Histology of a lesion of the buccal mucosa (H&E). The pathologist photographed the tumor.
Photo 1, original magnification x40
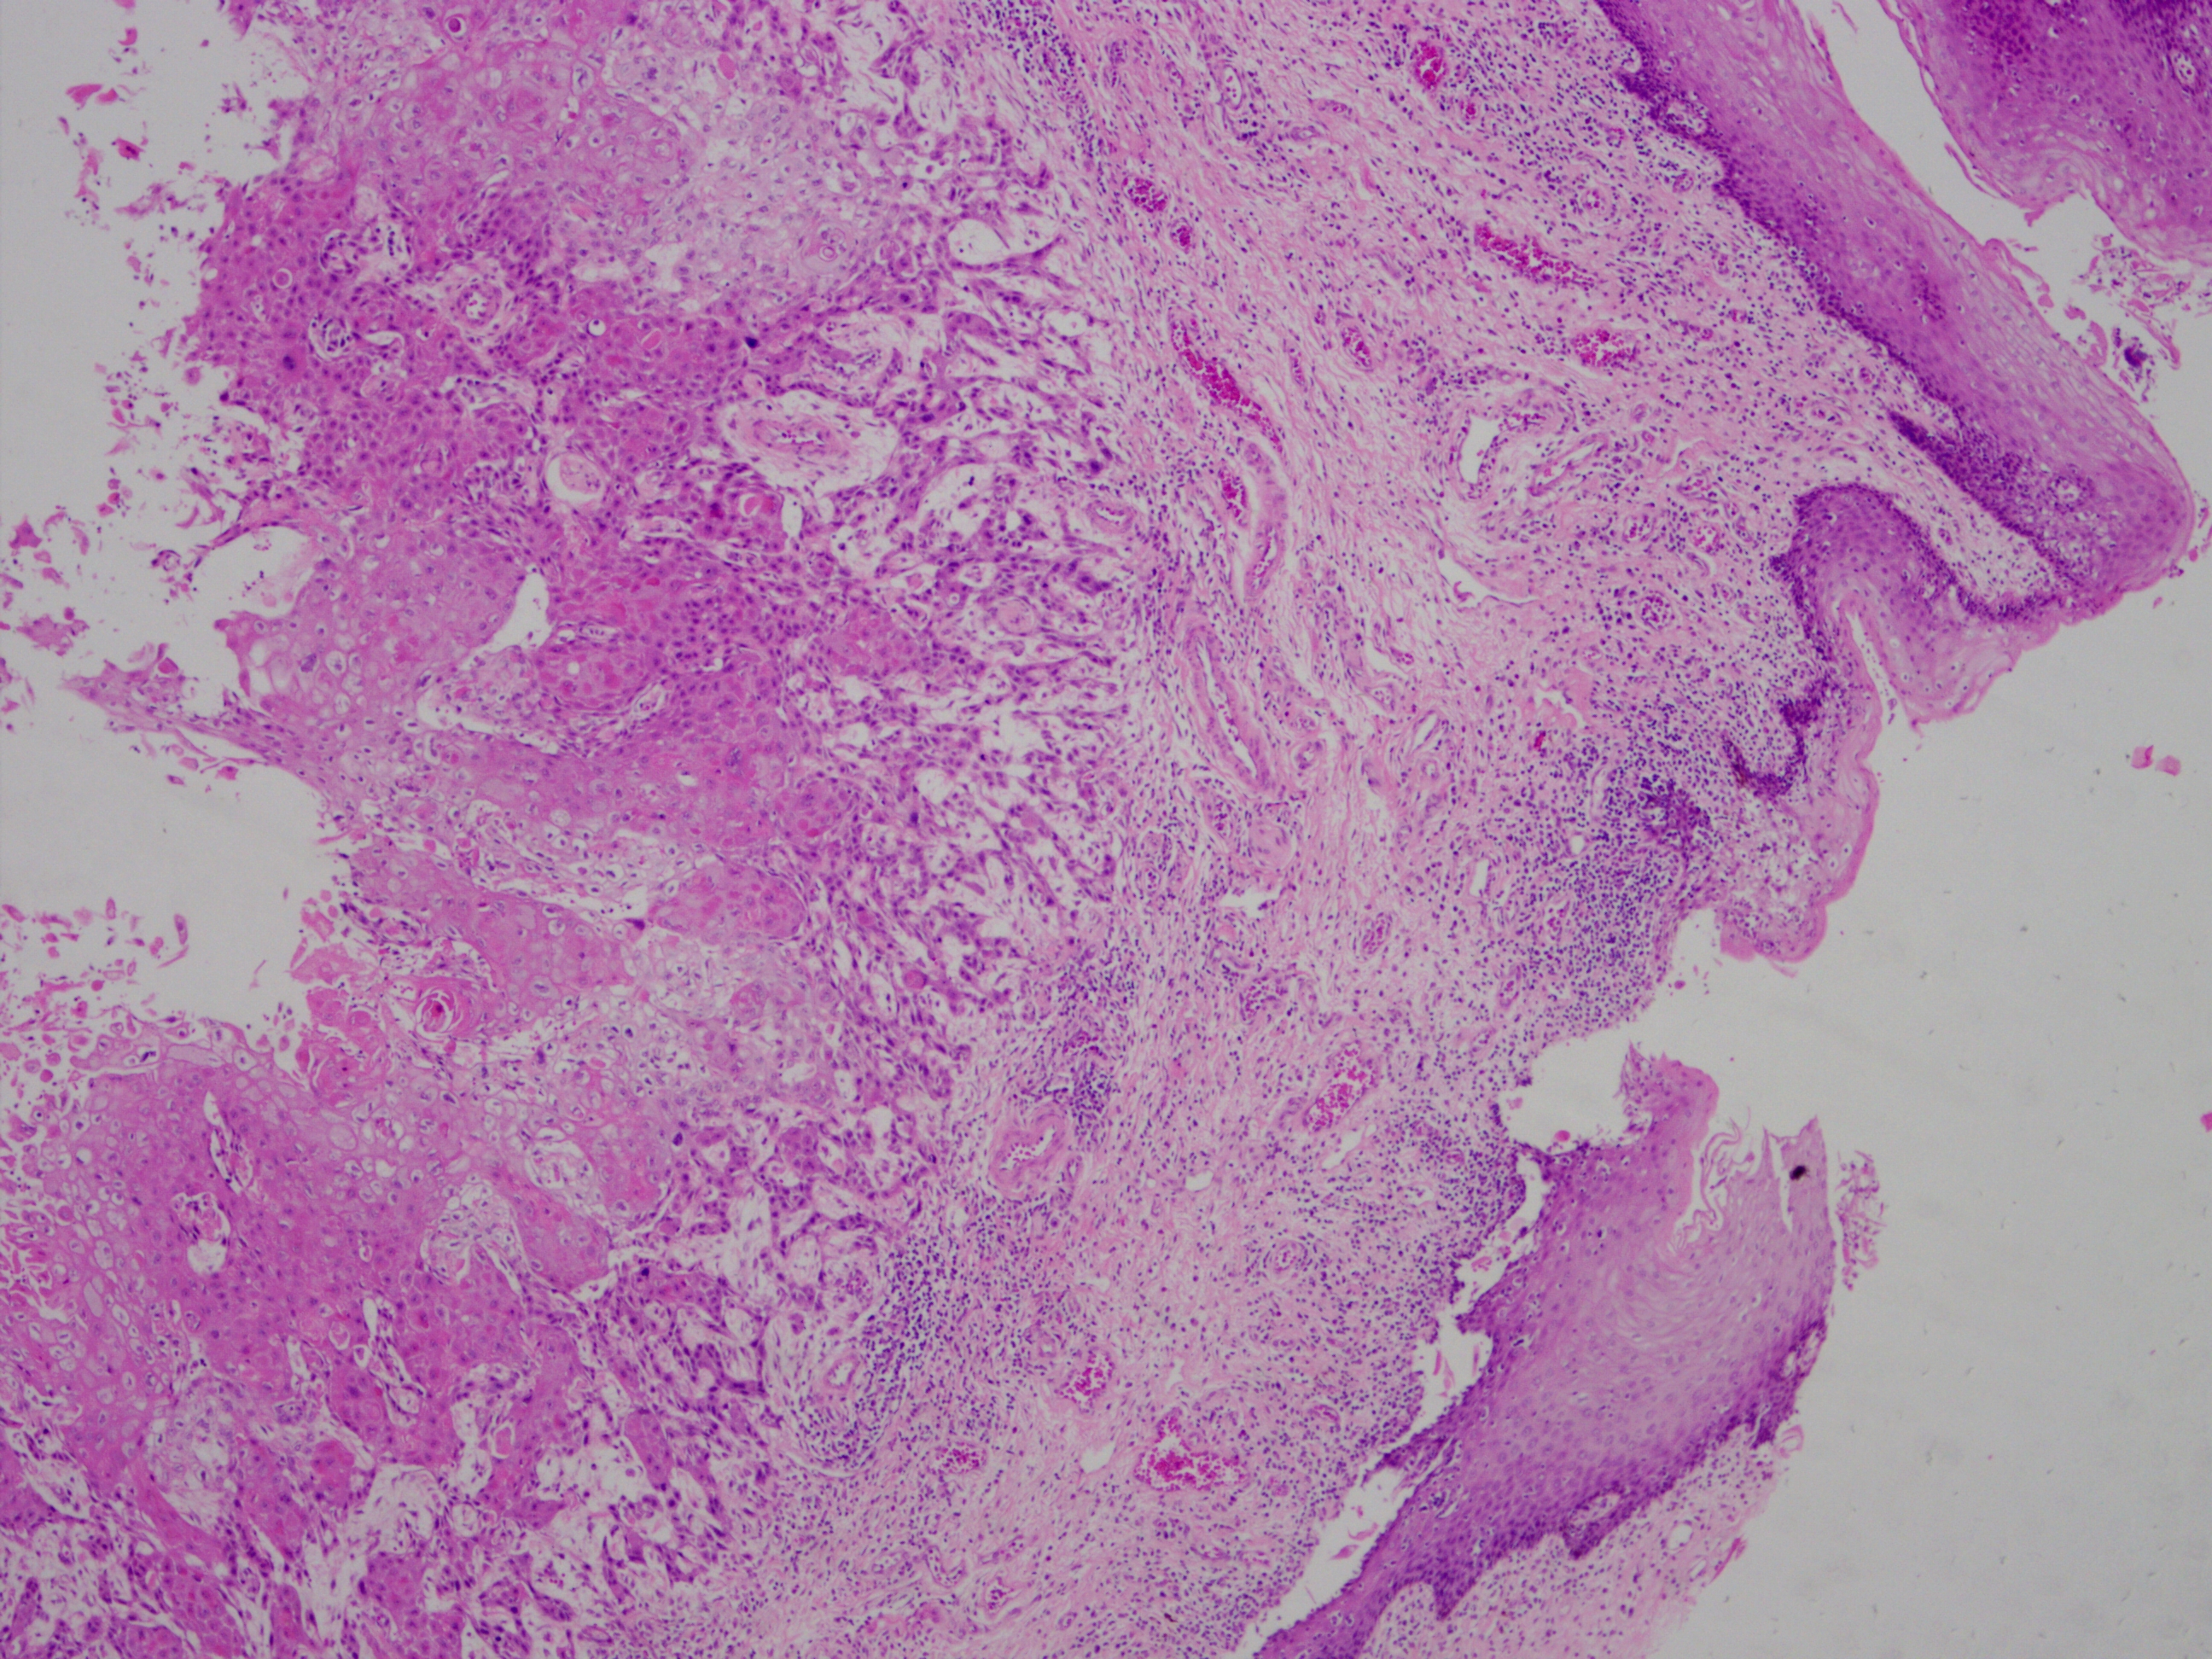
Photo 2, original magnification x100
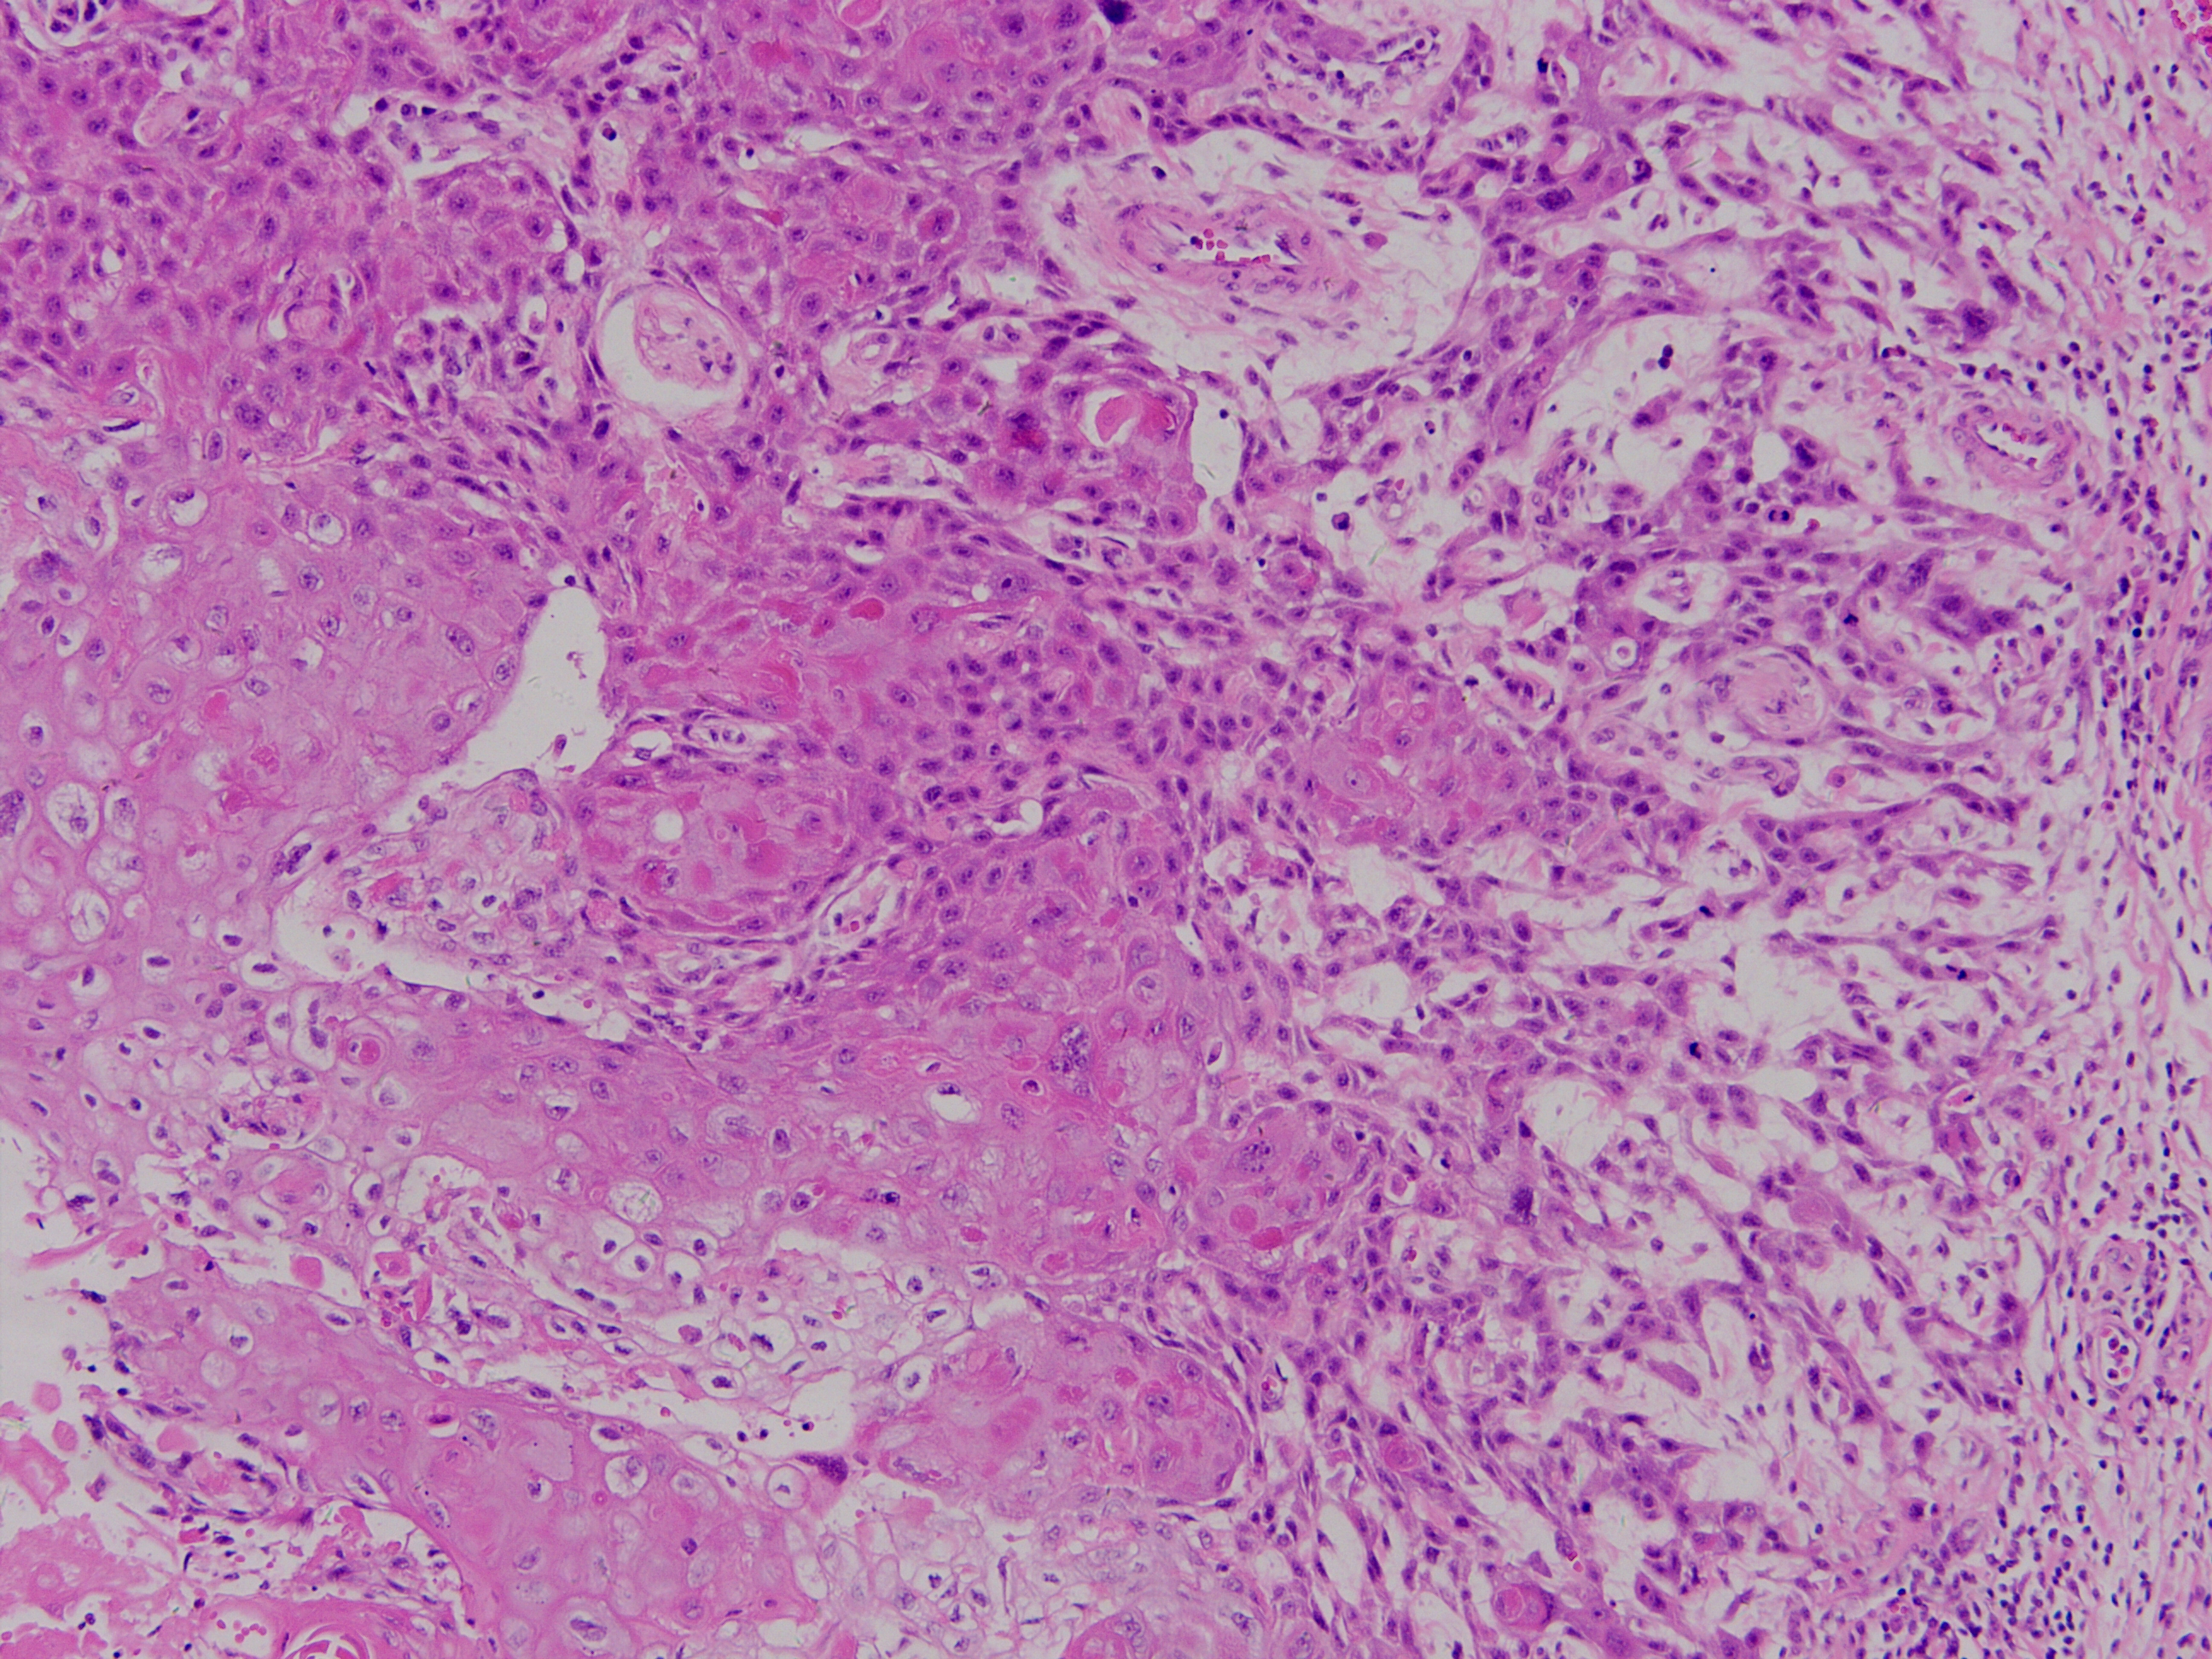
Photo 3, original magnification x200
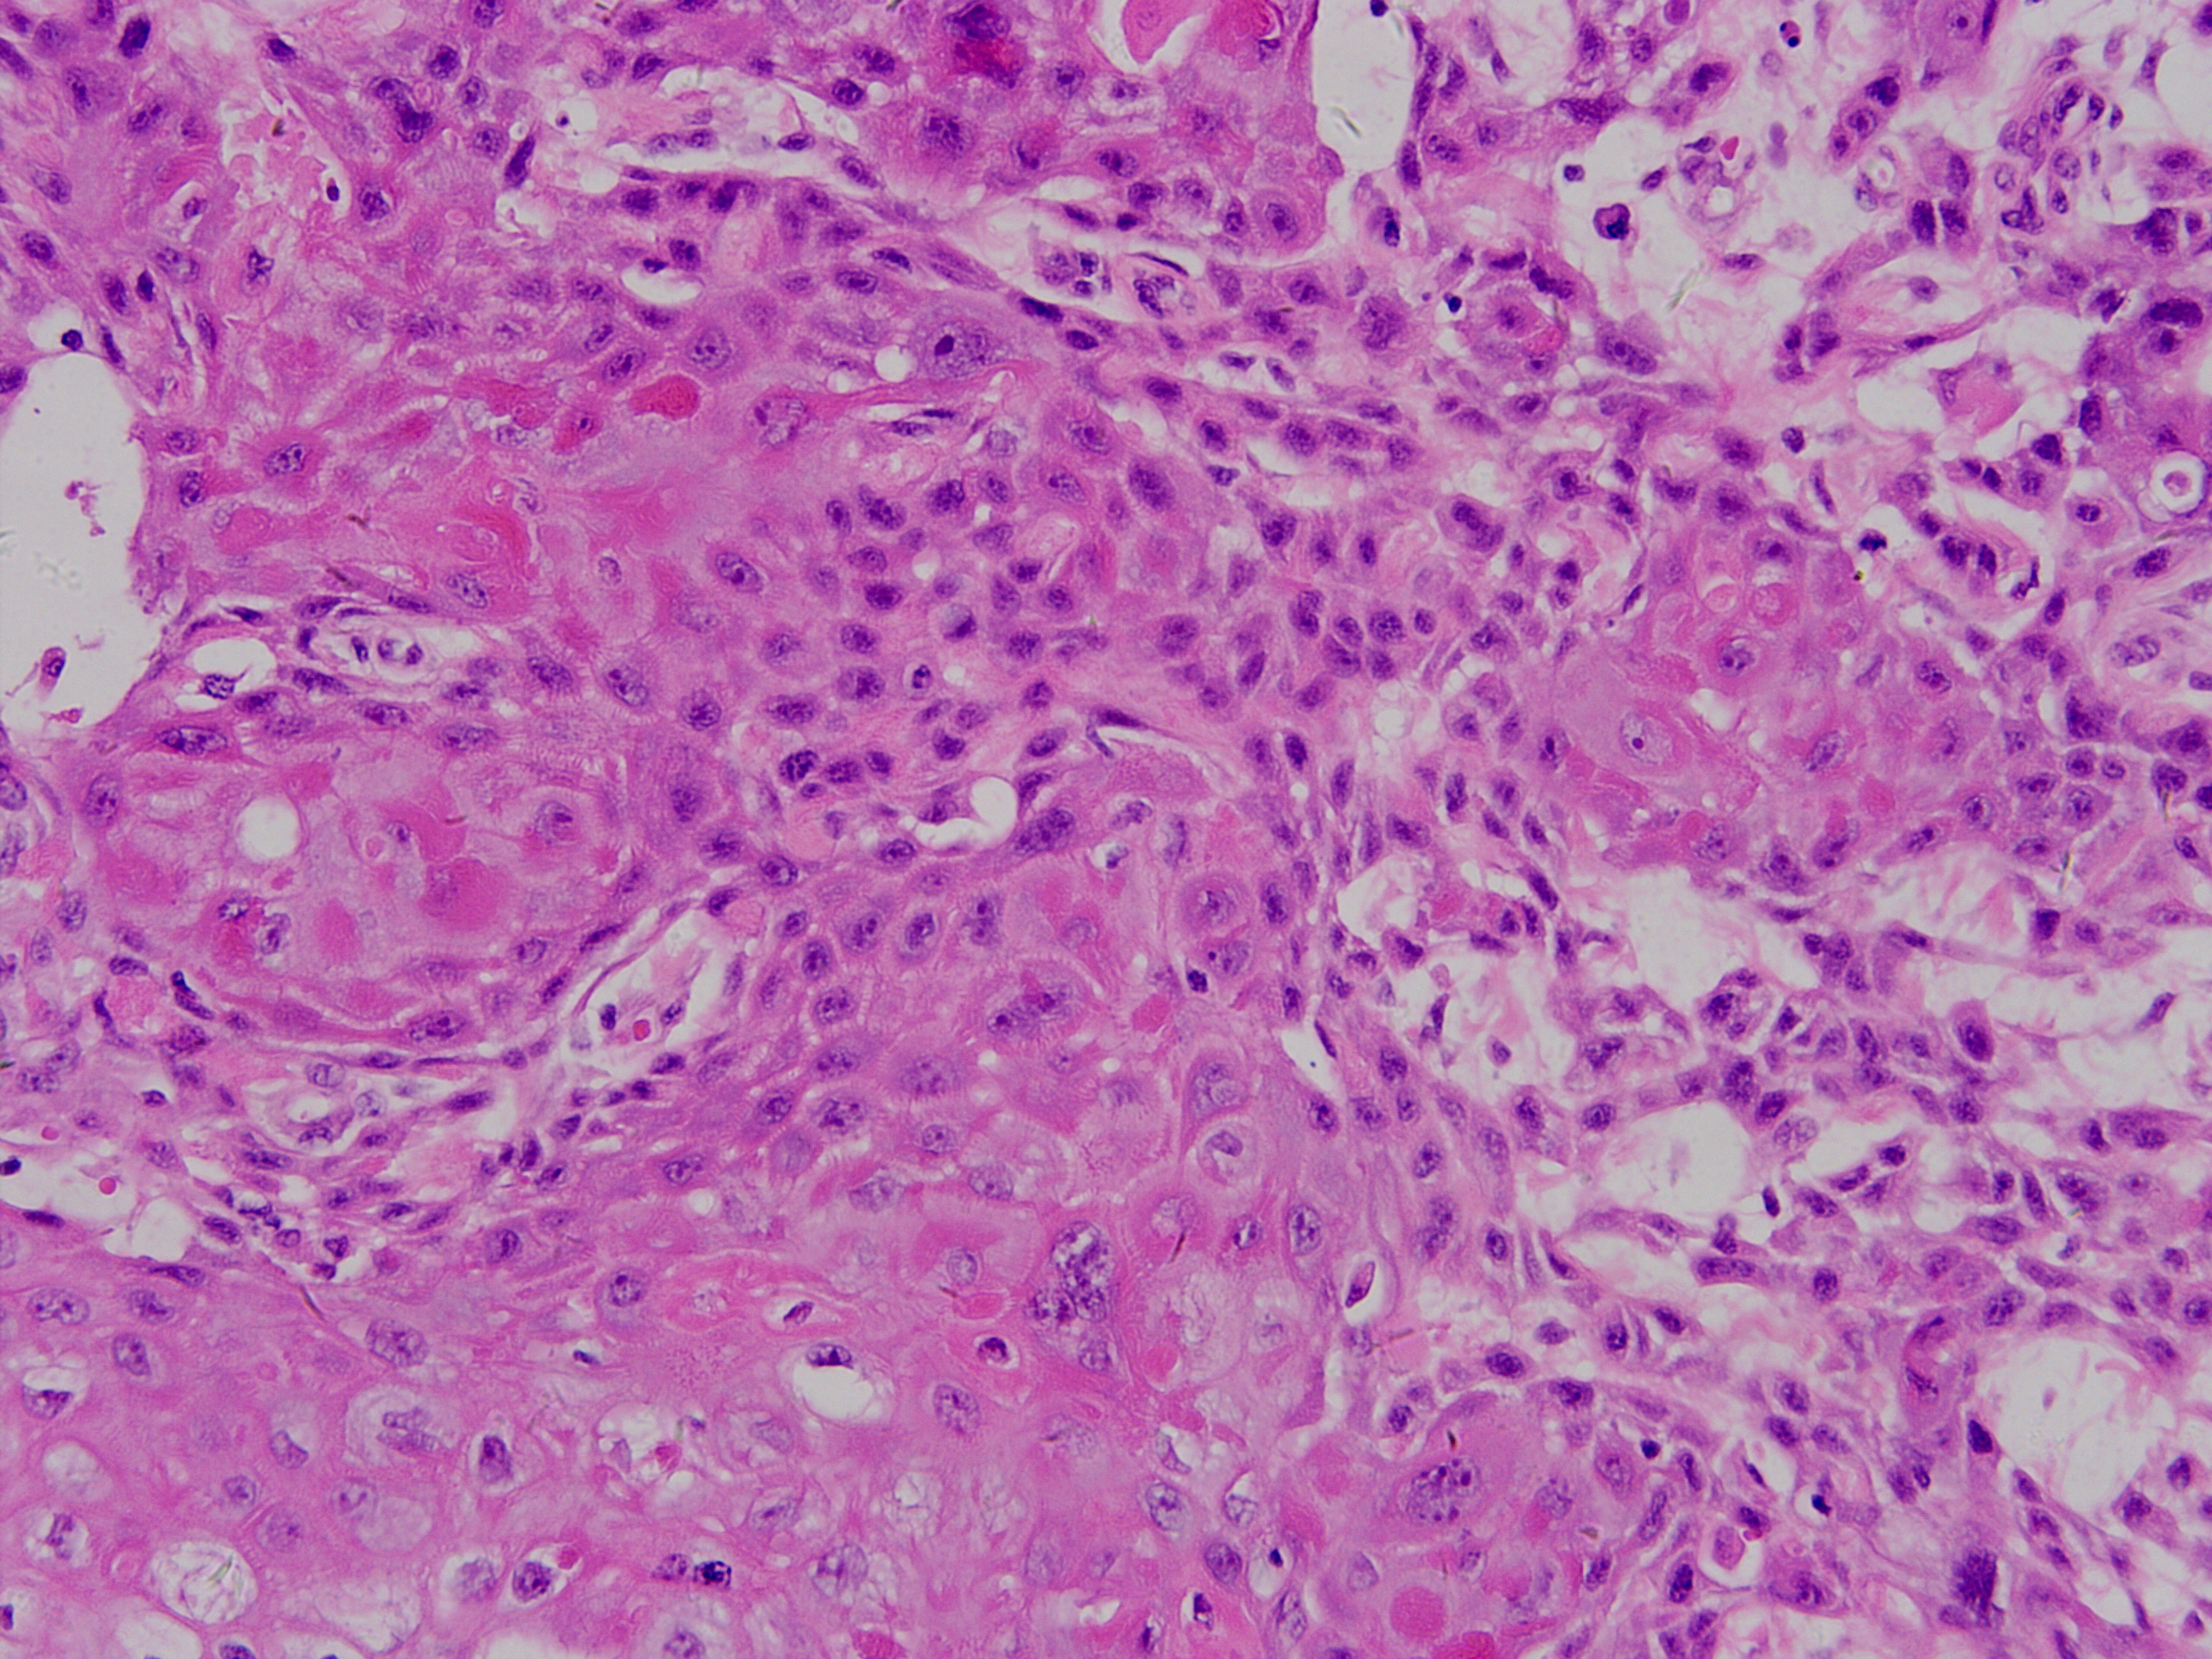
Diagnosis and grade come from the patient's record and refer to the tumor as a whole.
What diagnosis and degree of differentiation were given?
Moderately differentiated squamous cell carcinoma of the inner cheek.